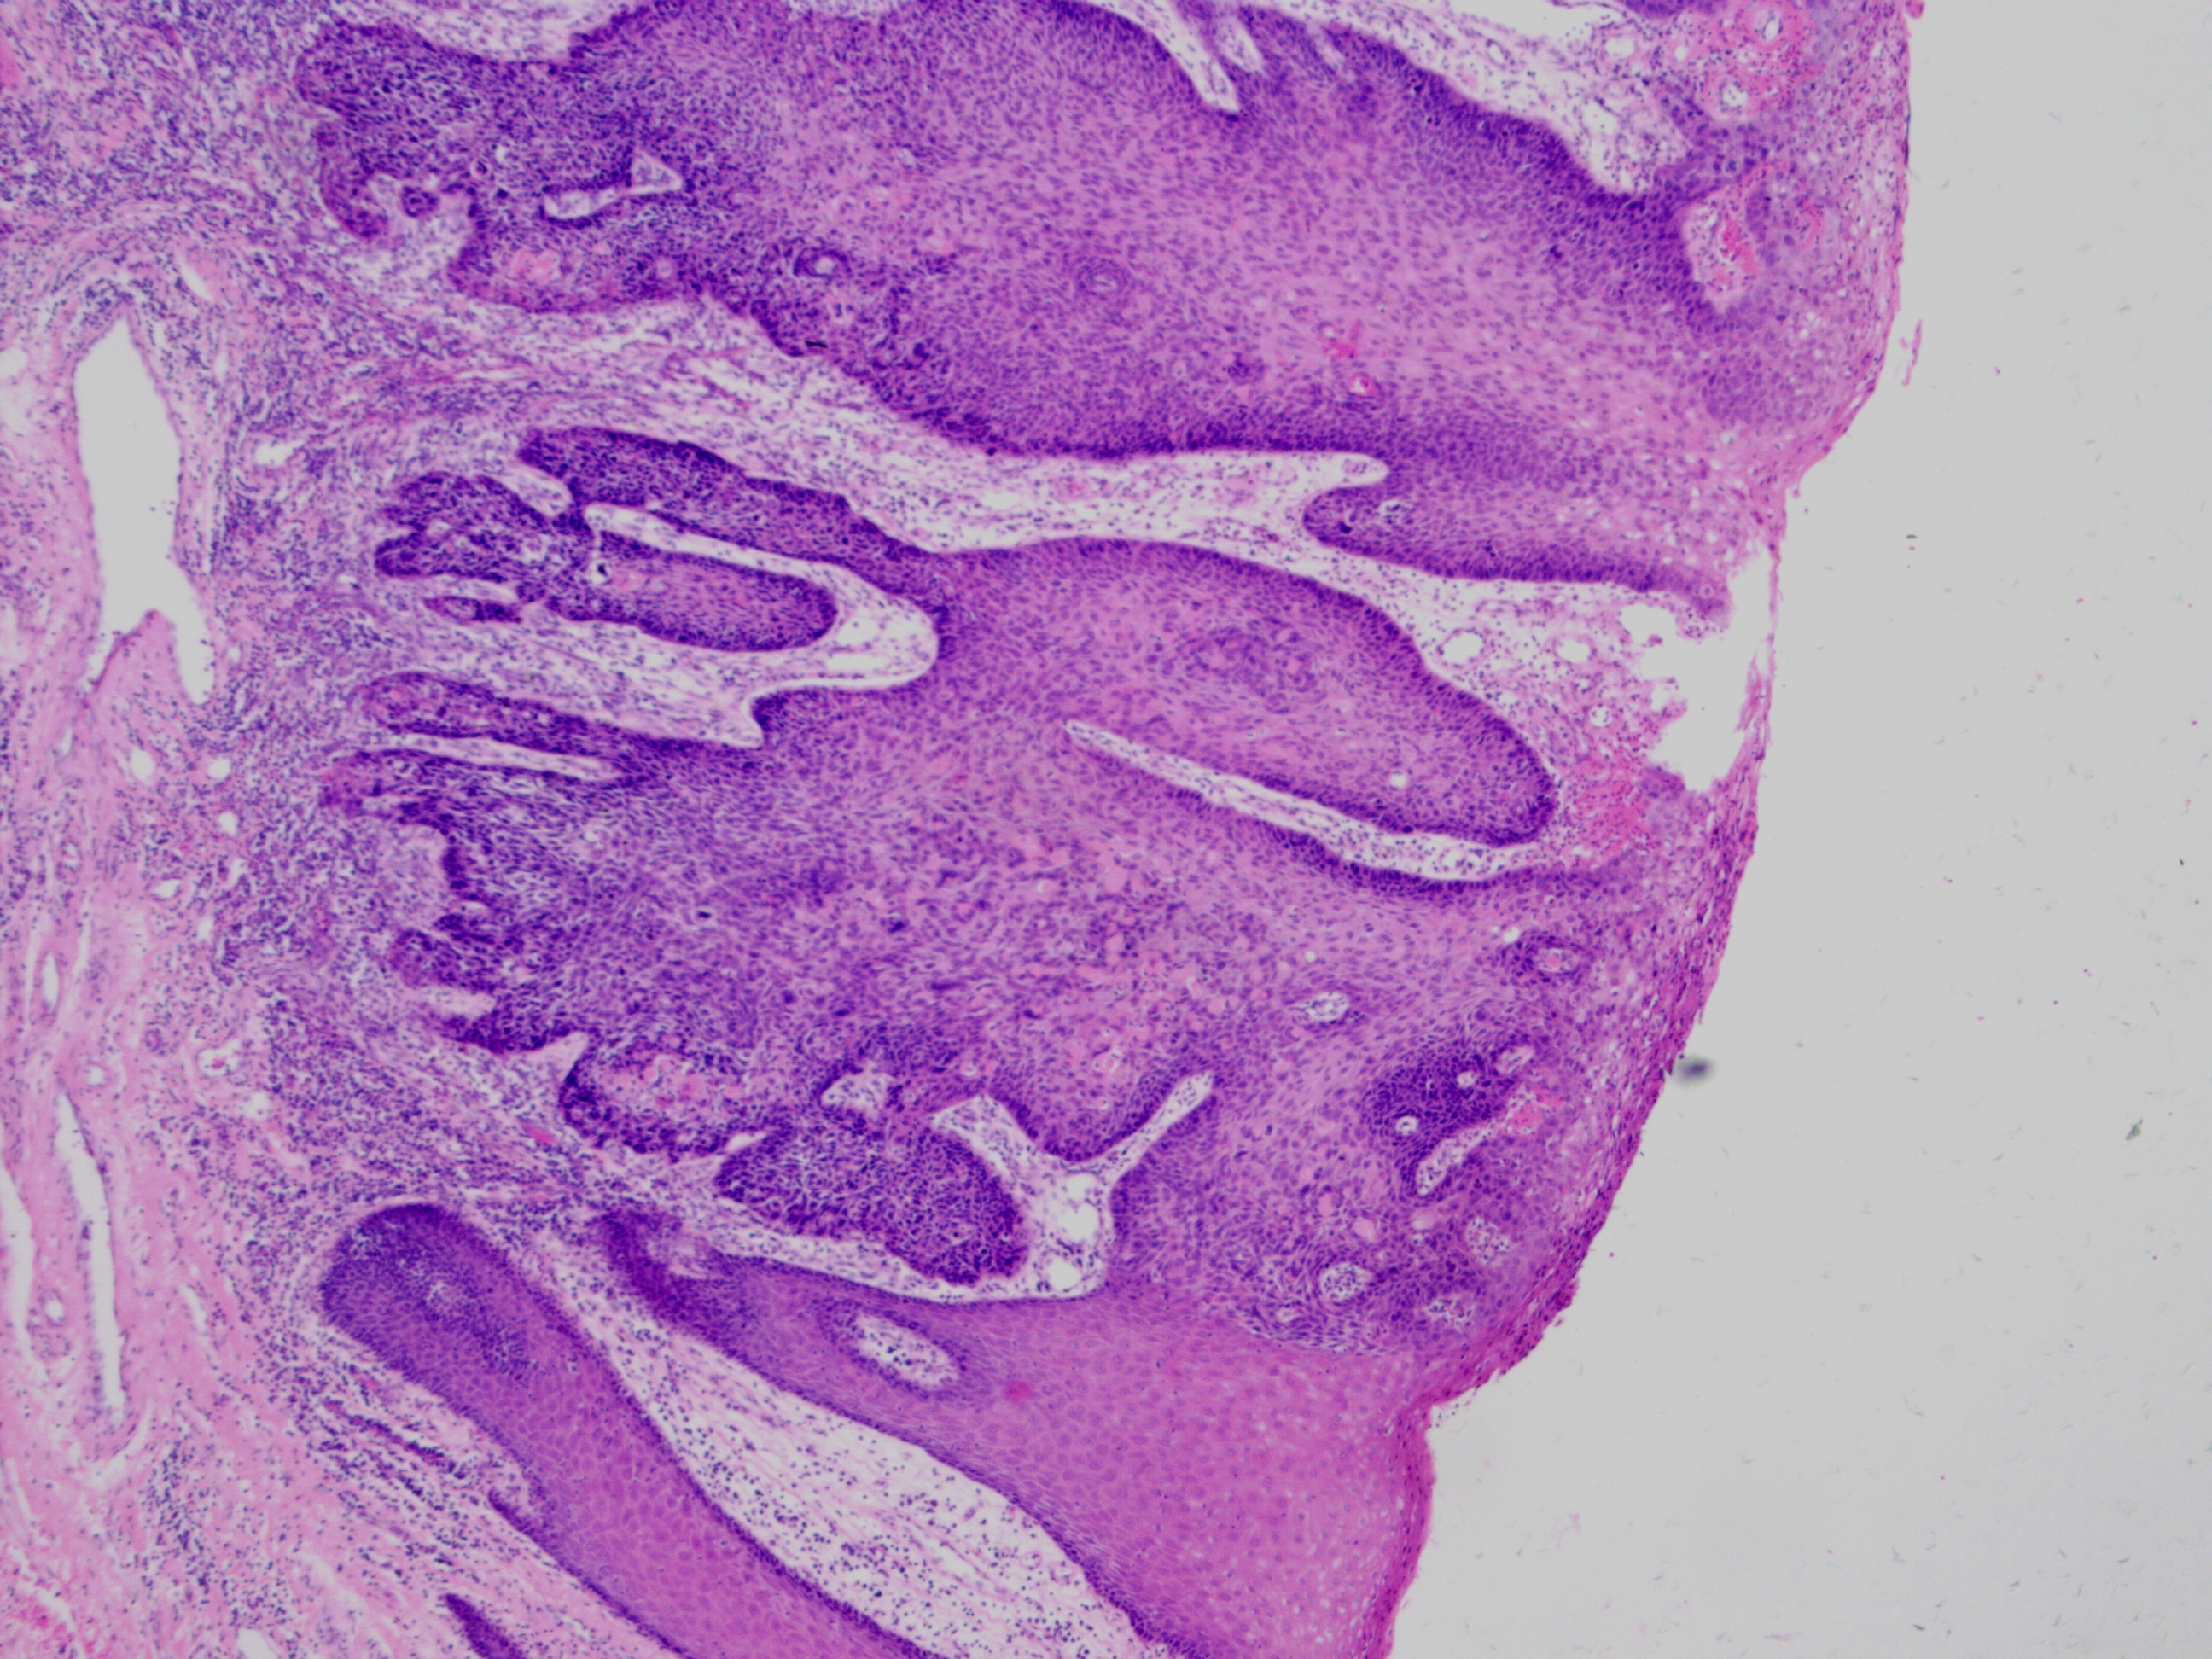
Figure 1. H&E, original magnification ×40.
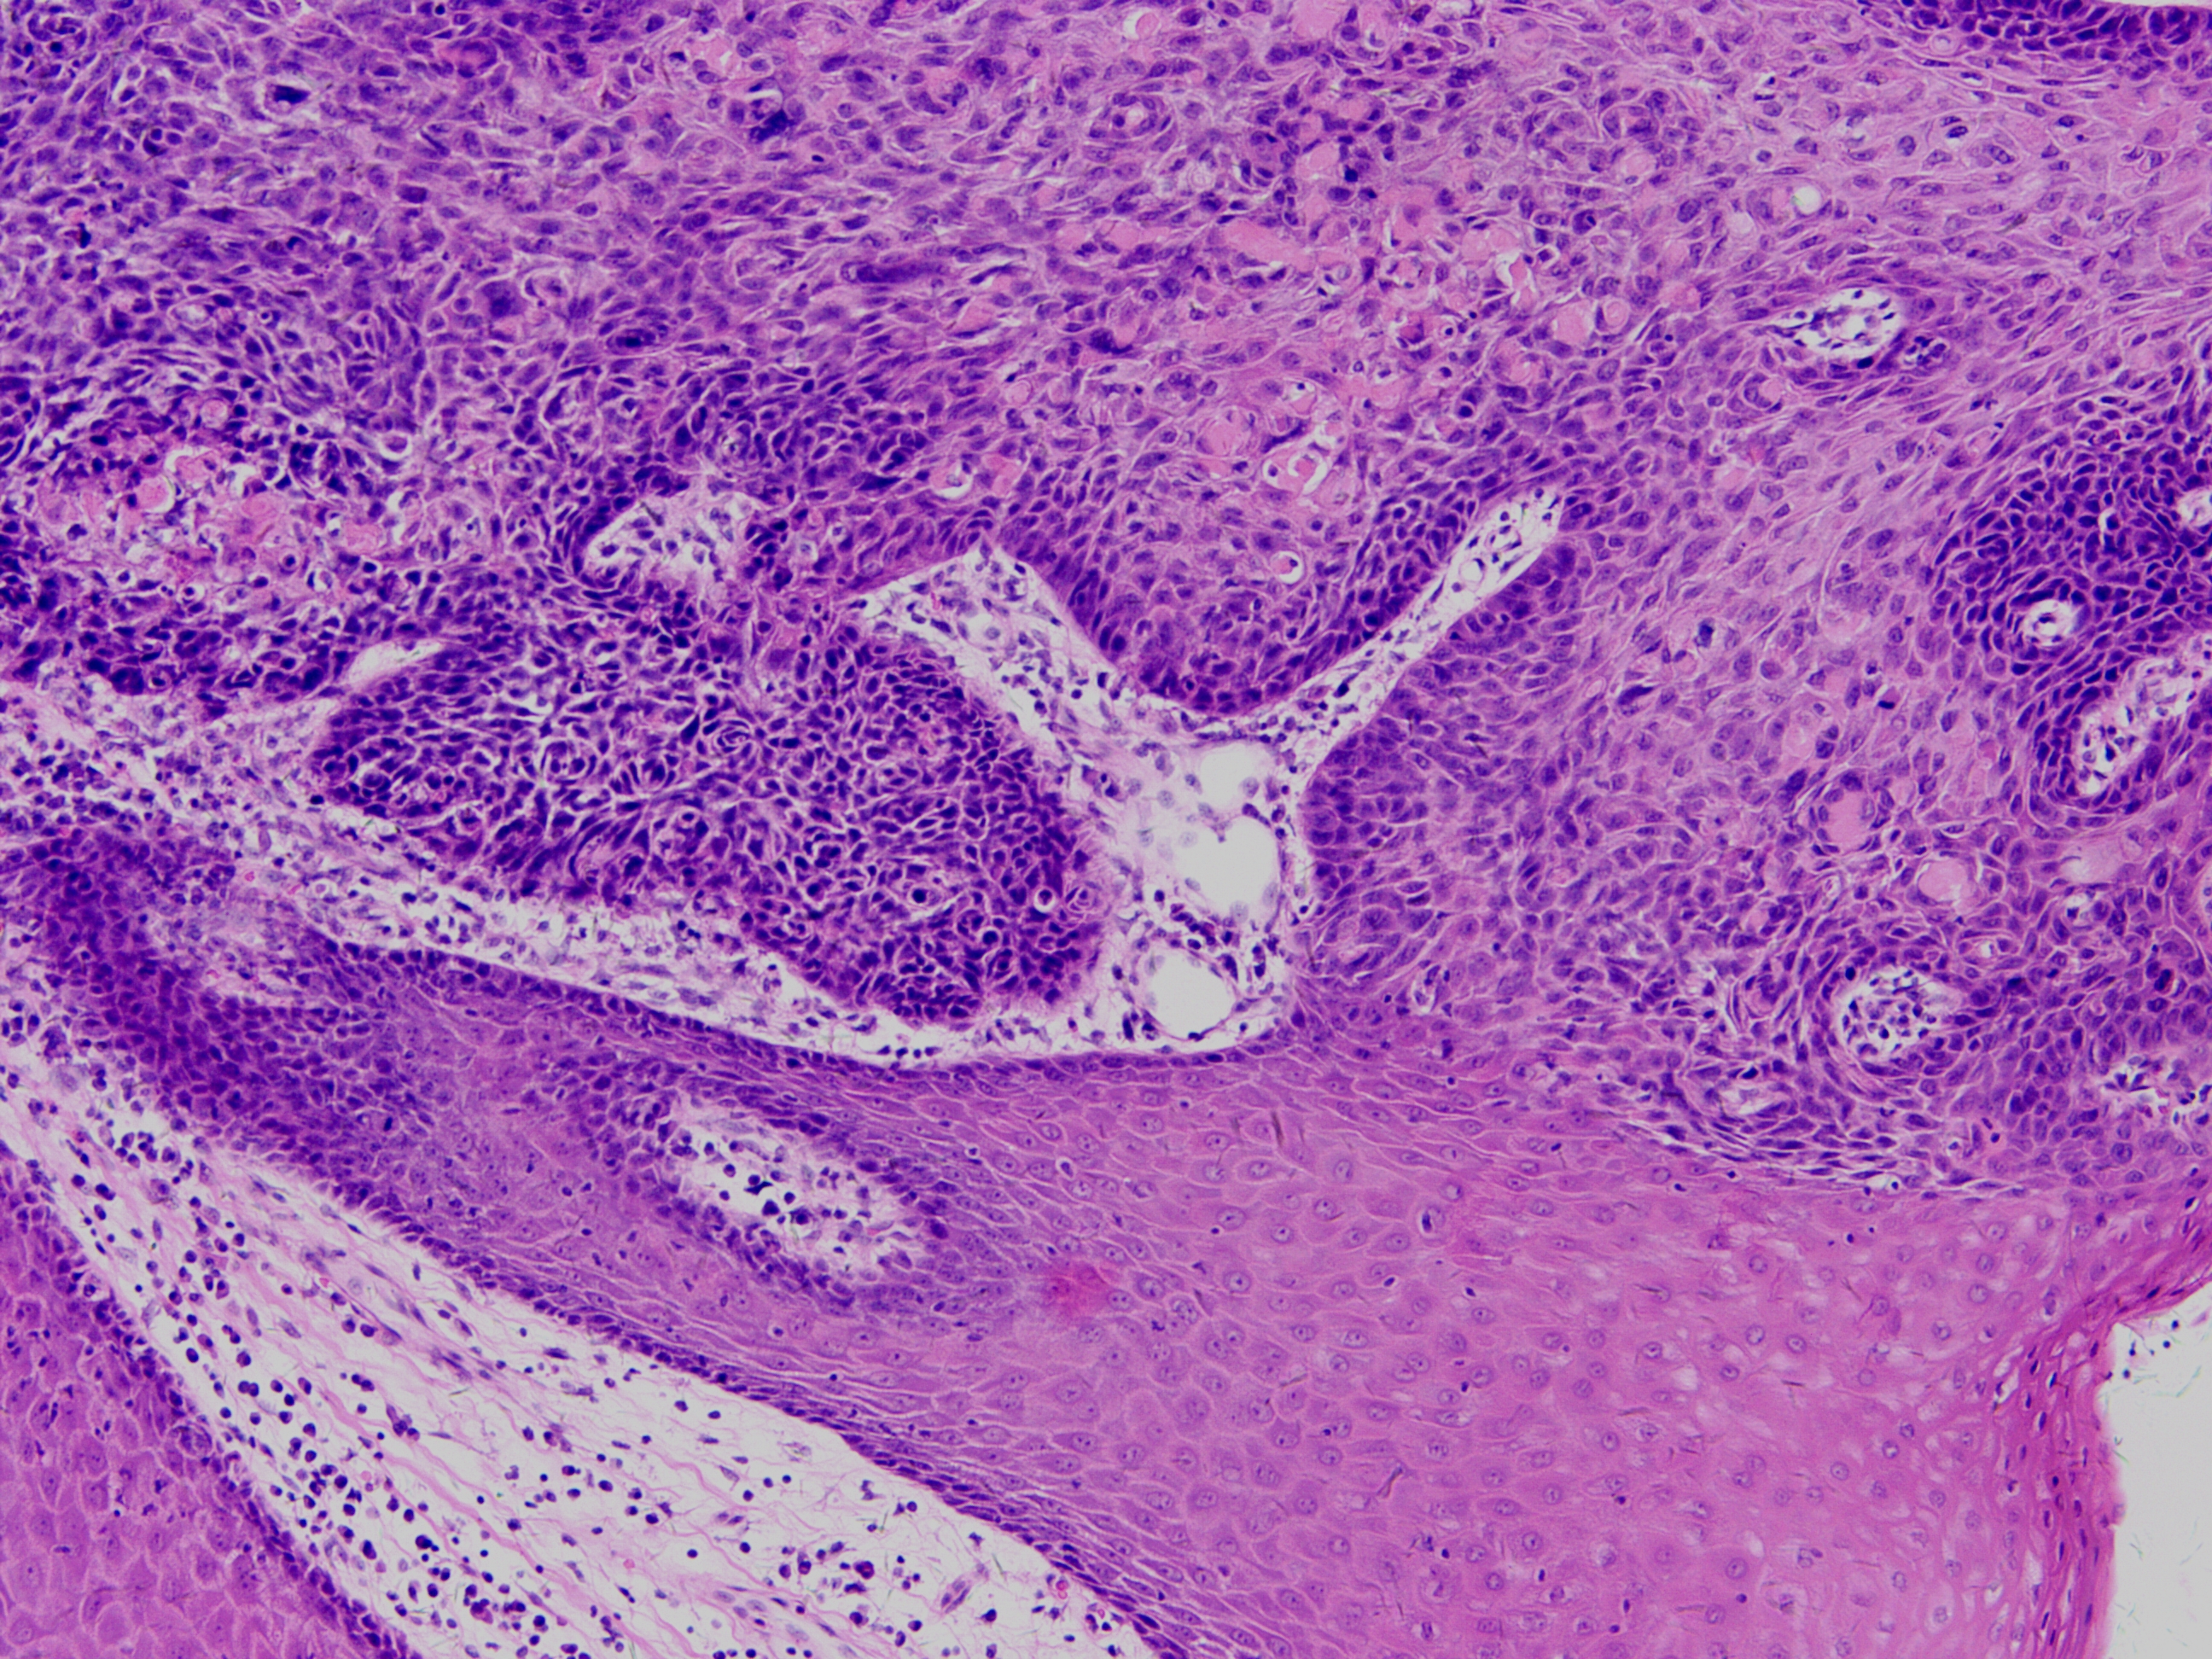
Figure 2. H&E, original magnification ×100.
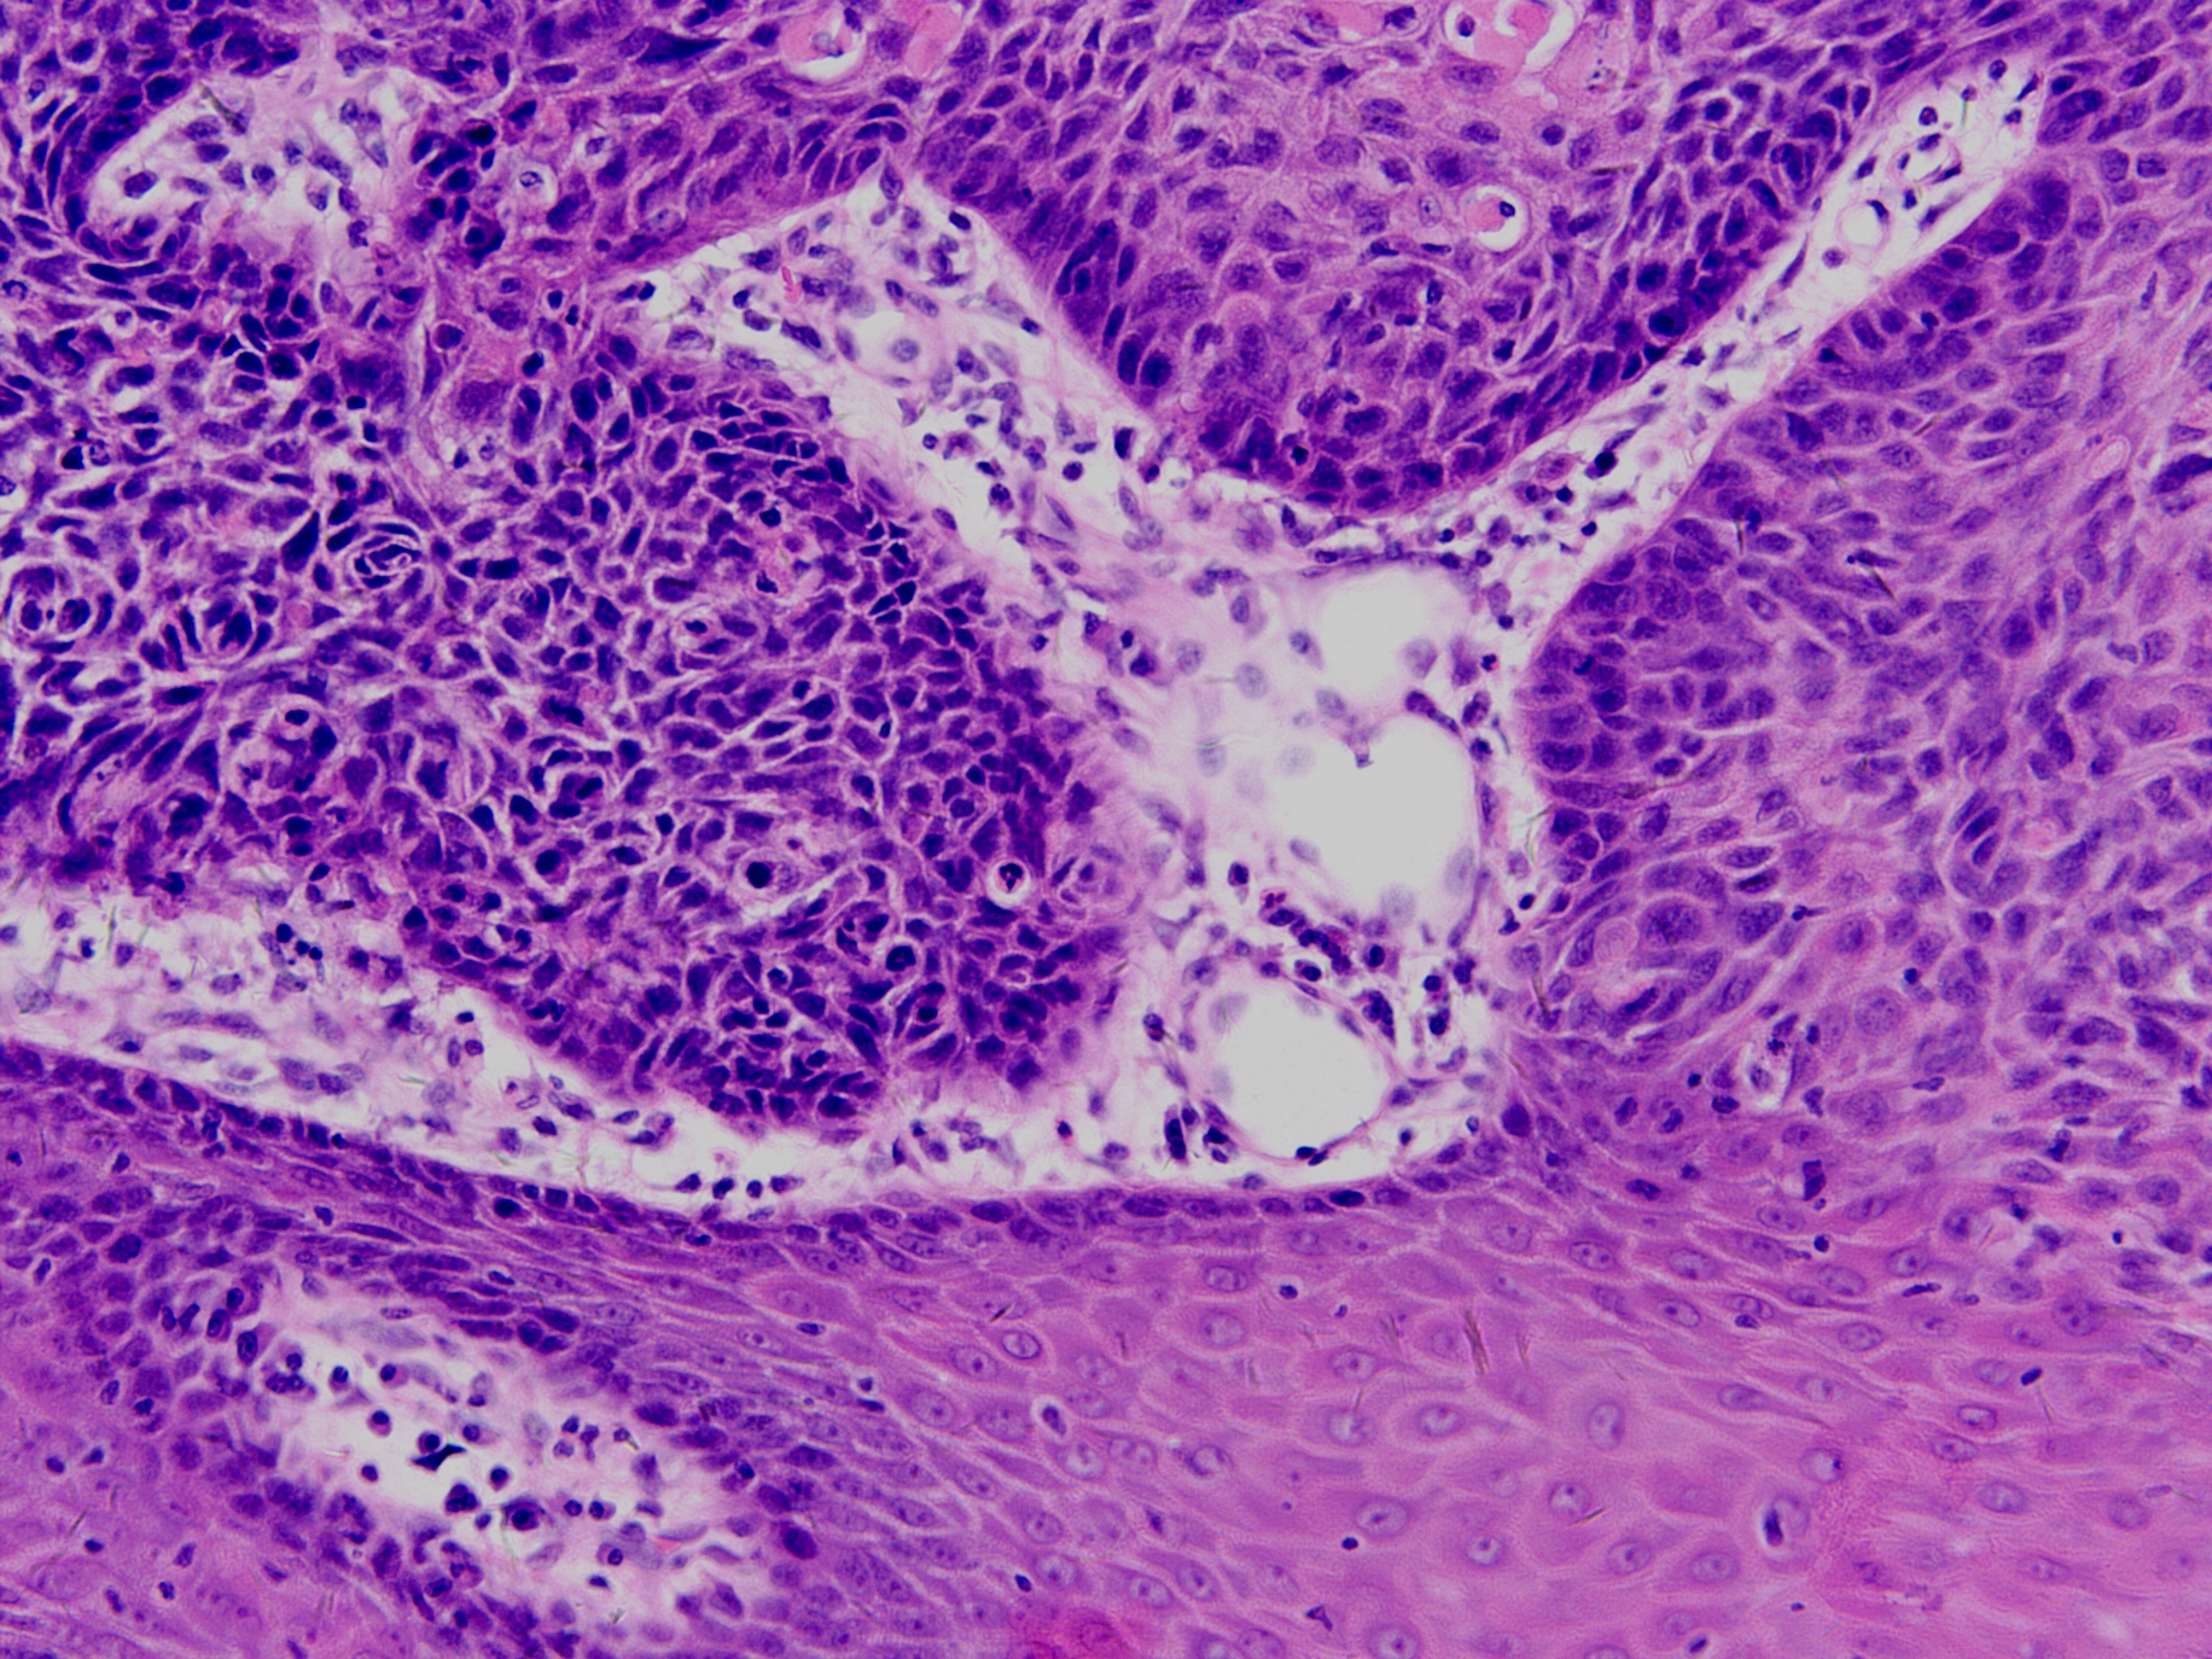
Figure 3. H&E, original magnification ×200.
Formalin-fixed, paraffin-embedded tissue from the tongue, stained with H&E; three views of one area from the lesion.
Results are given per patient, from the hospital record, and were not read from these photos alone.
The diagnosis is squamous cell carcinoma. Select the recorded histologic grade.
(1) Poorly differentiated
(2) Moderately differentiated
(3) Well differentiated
Answer: (3) Well differentiated.
No evidence of perineural invasion, intravascular tumor emboli or regional lymph node metastasis is recorded. The surgical margin was recorded as clear of tumor.